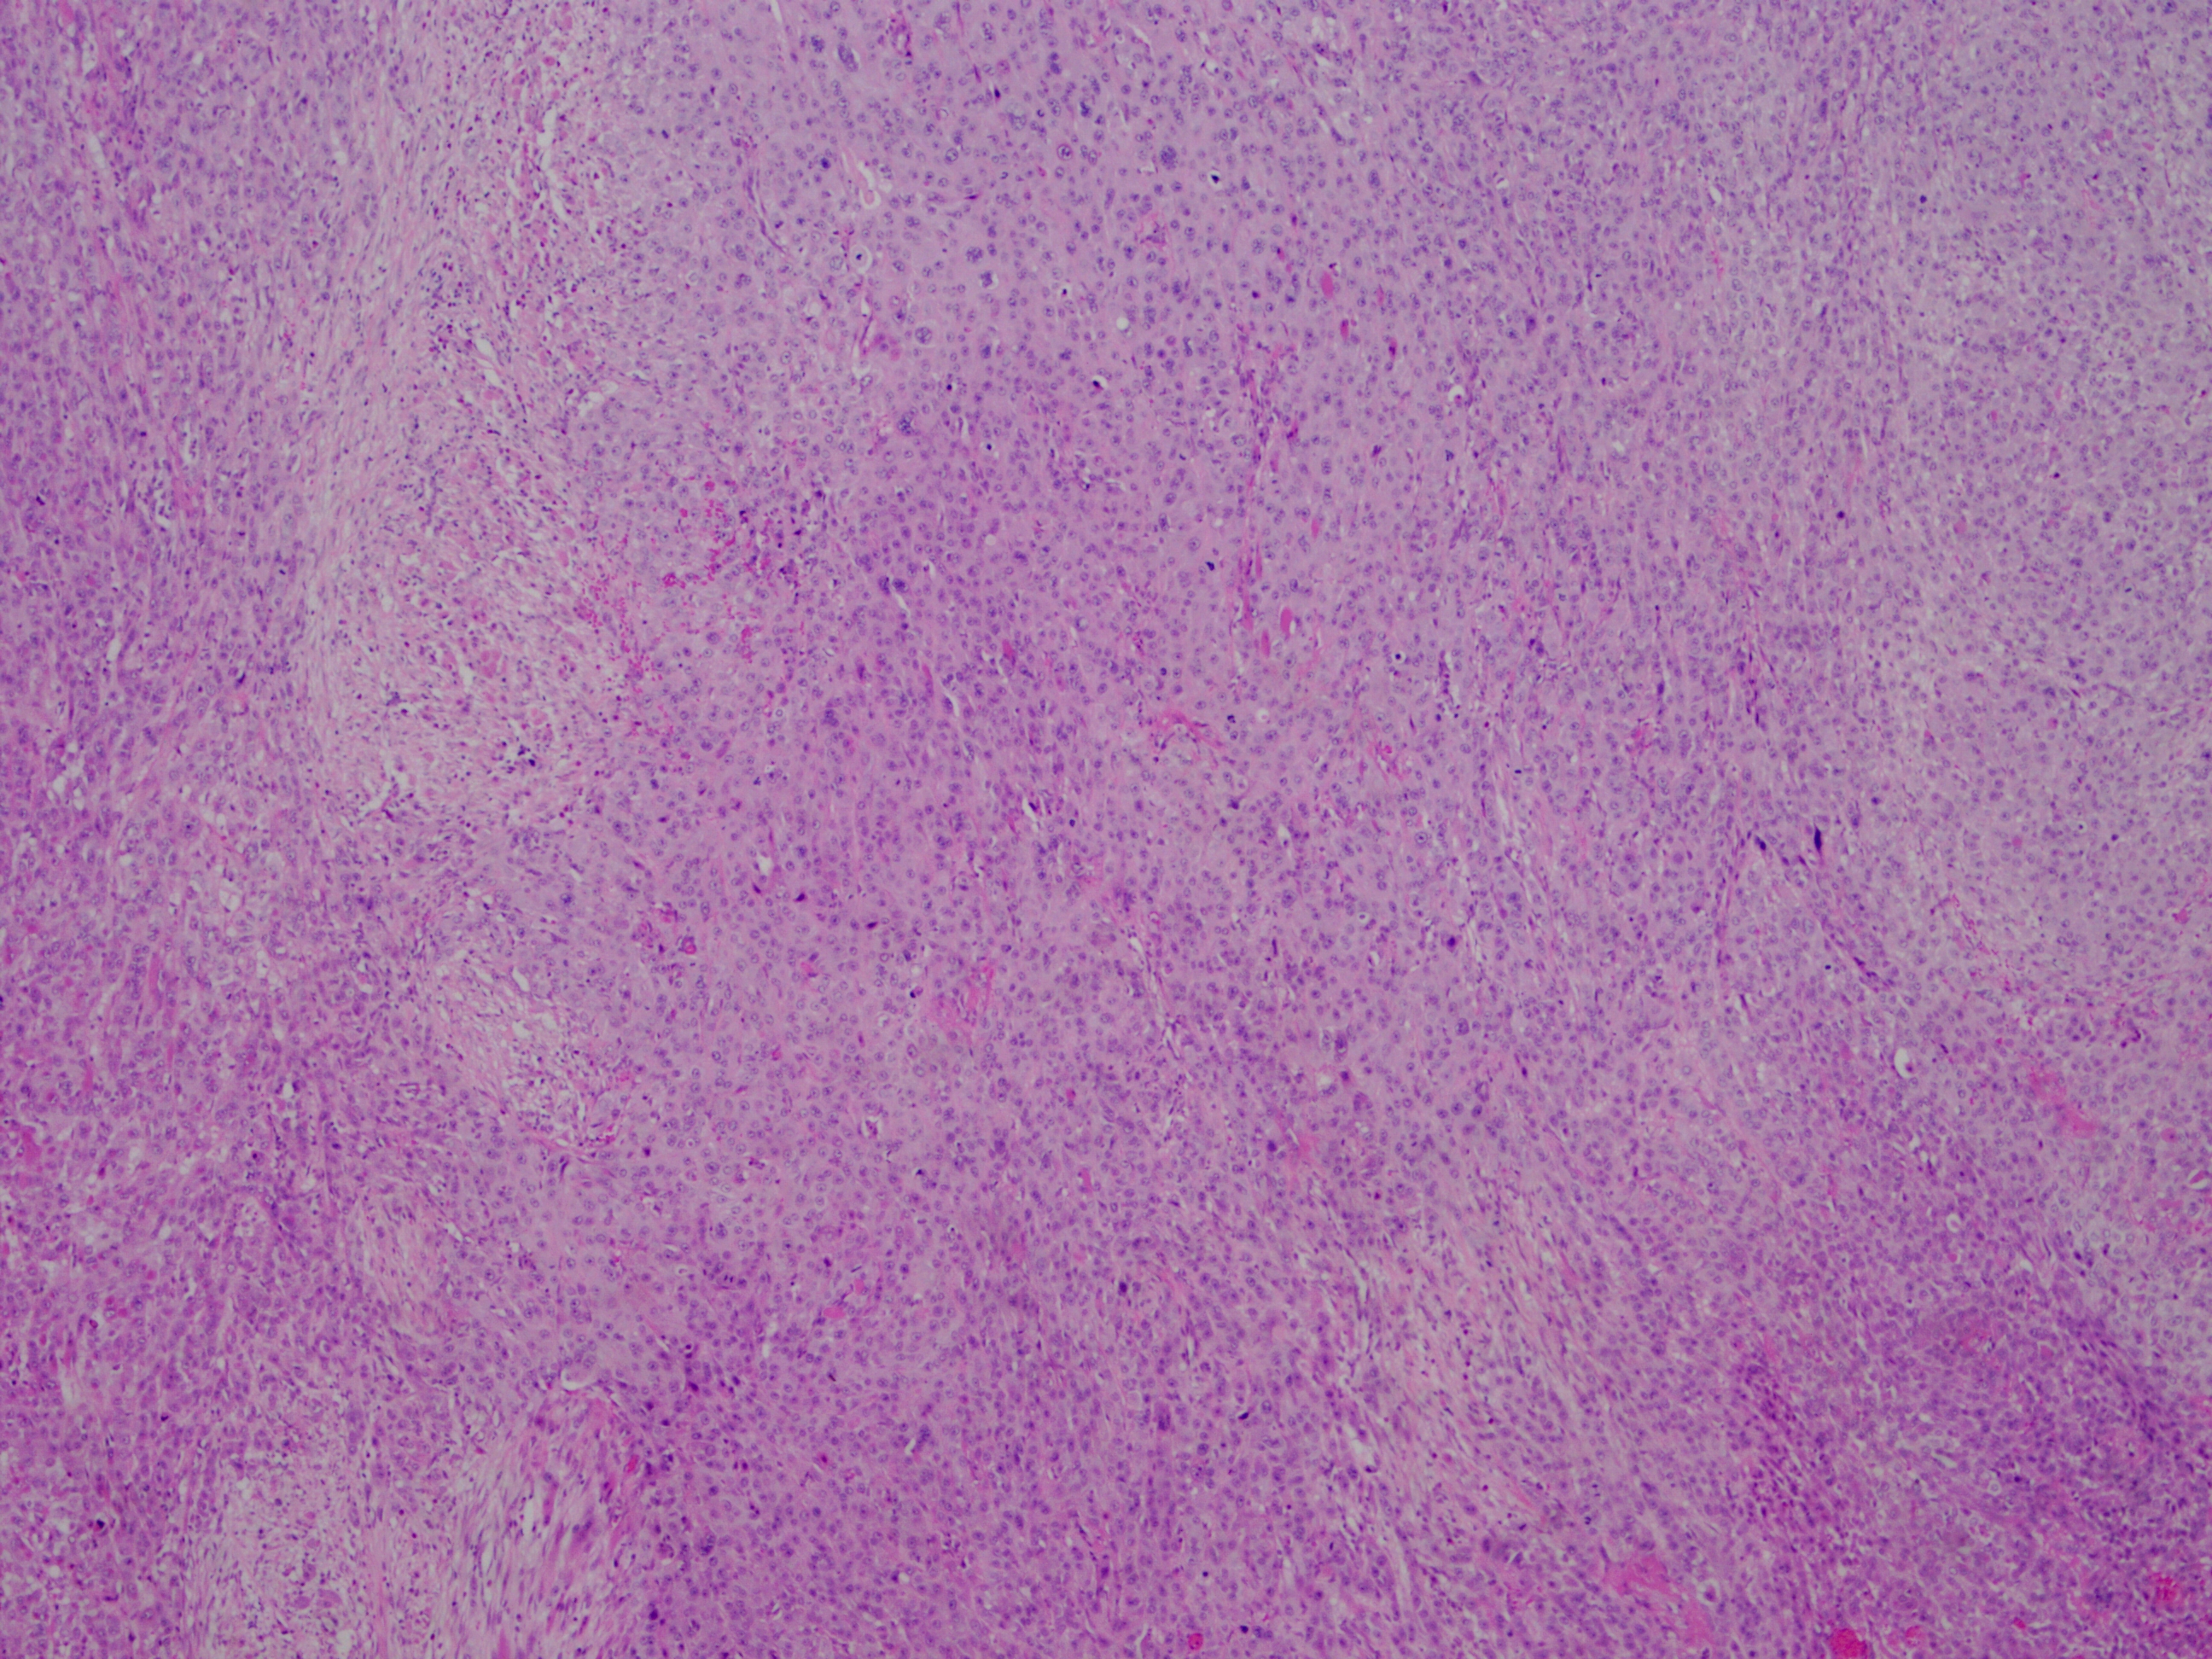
(H&E, total magnification 40×)
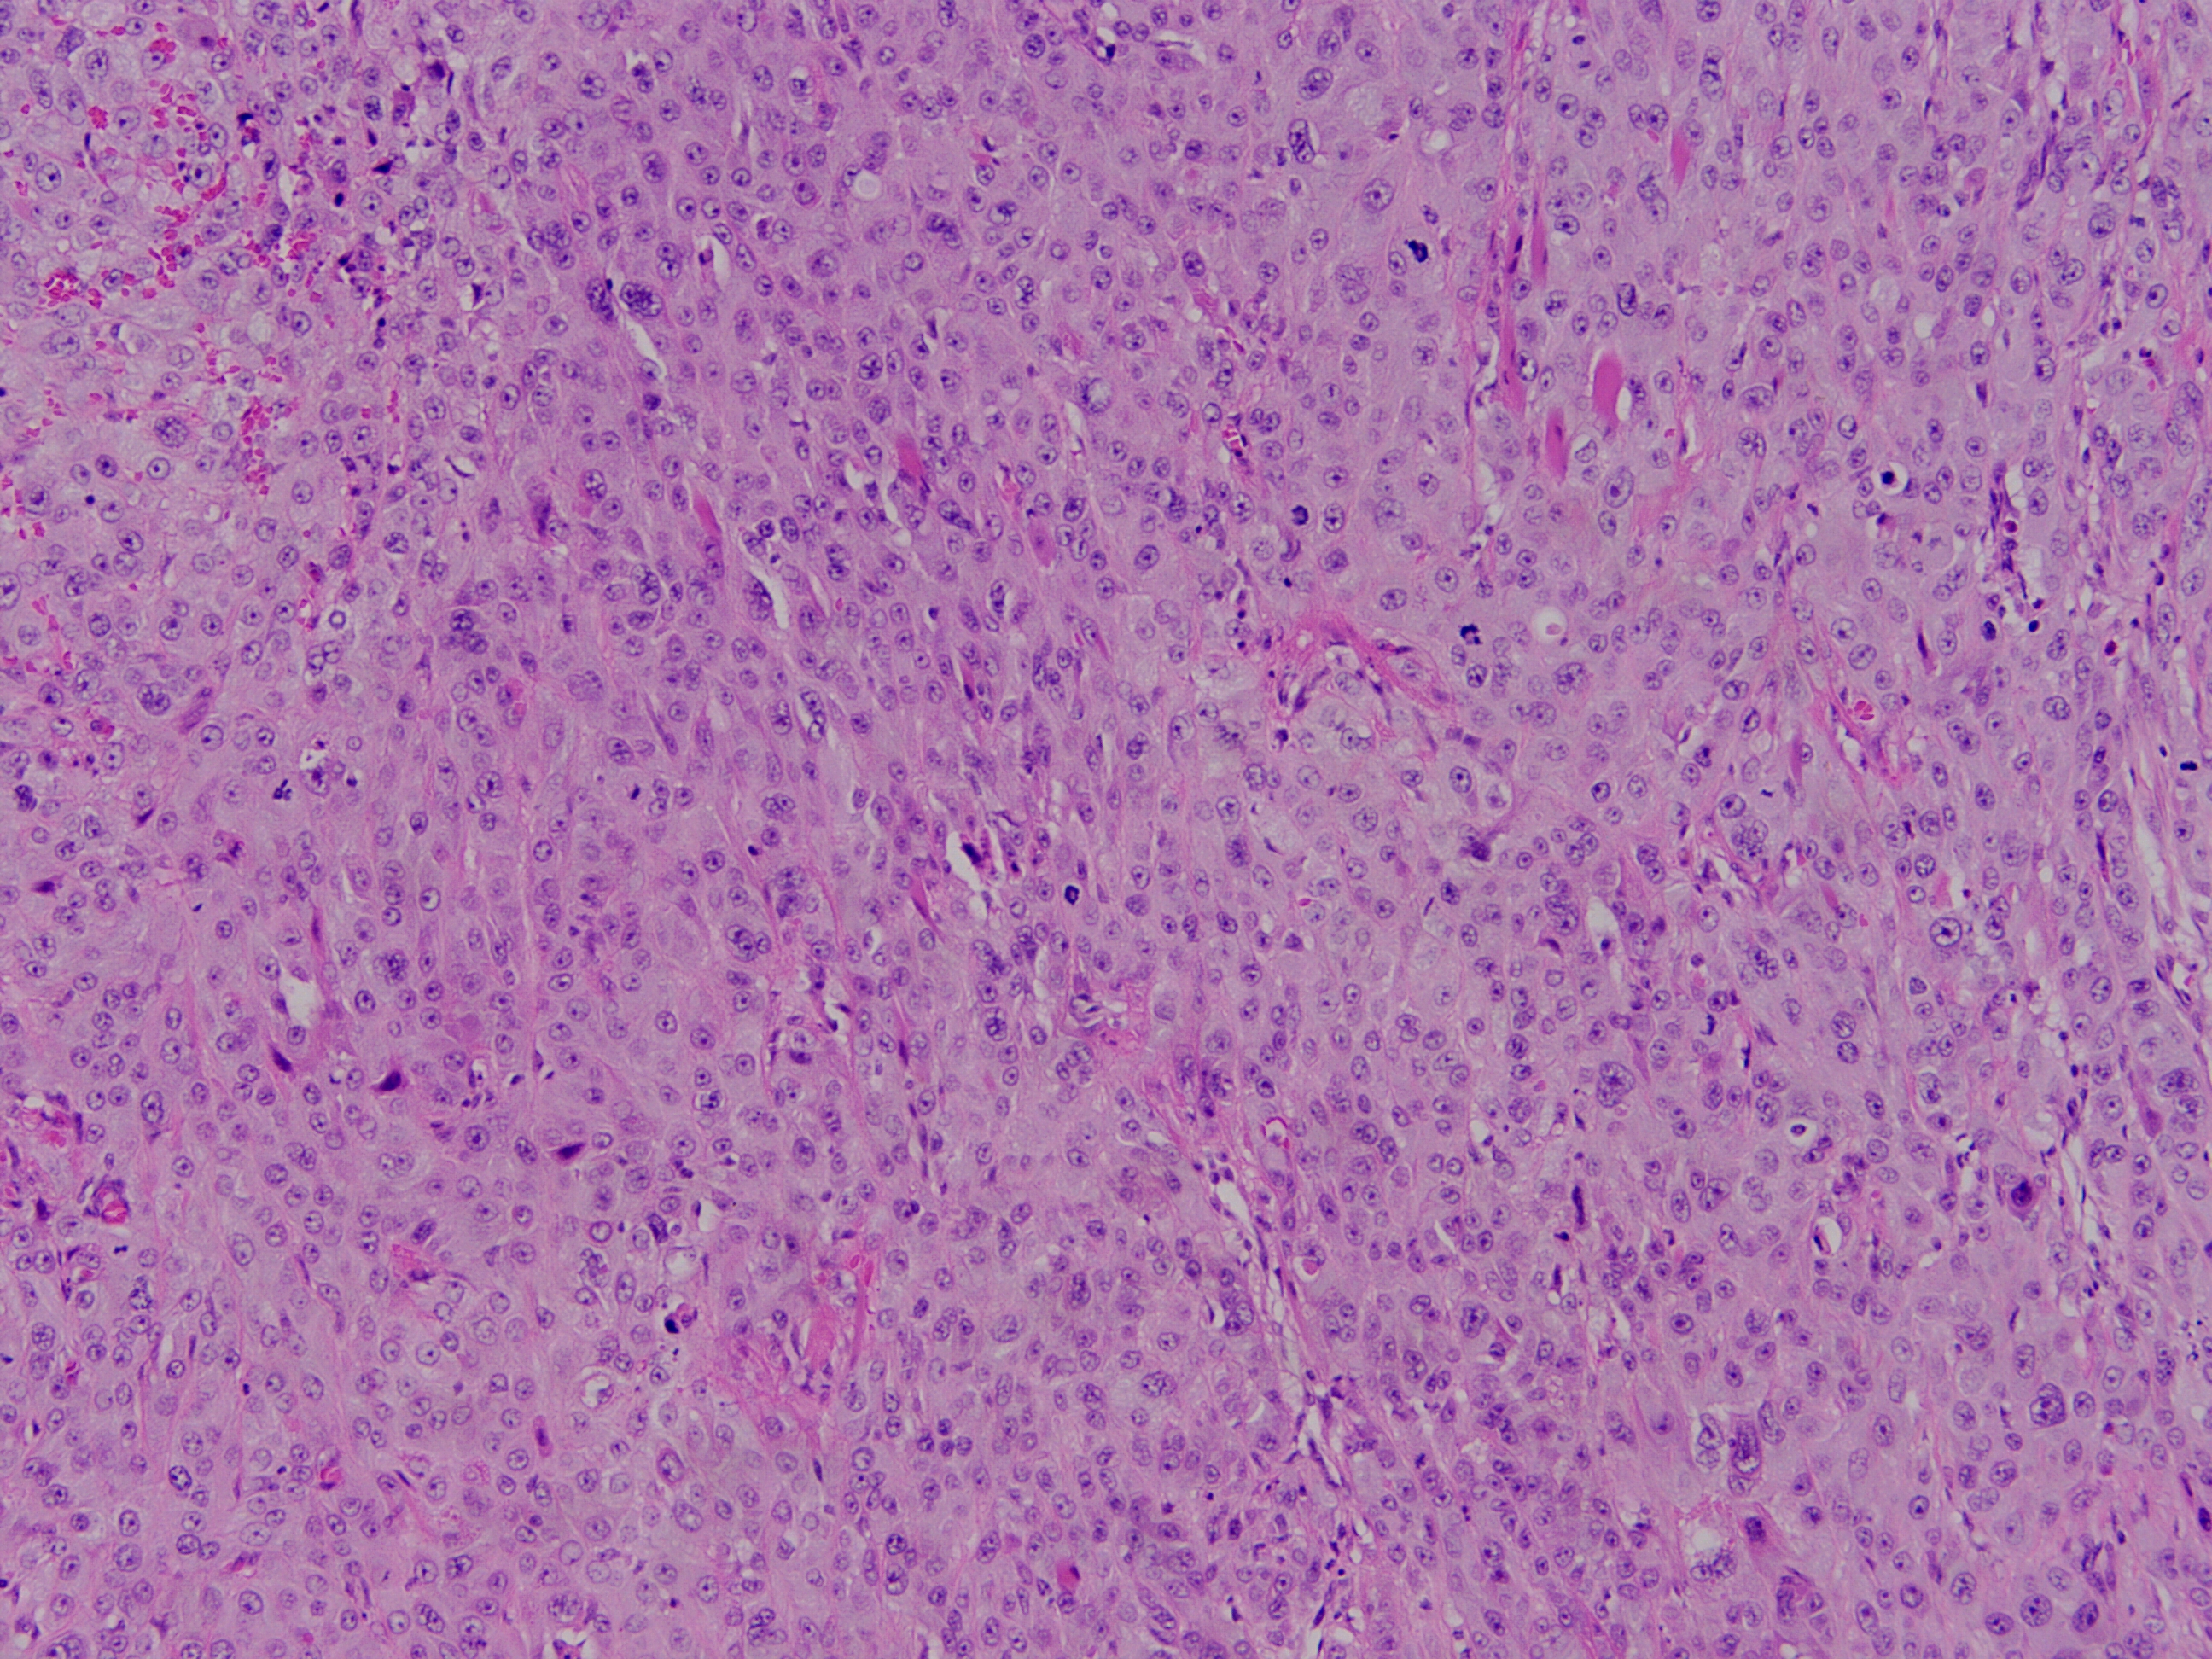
(H&E, total magnification 100×)
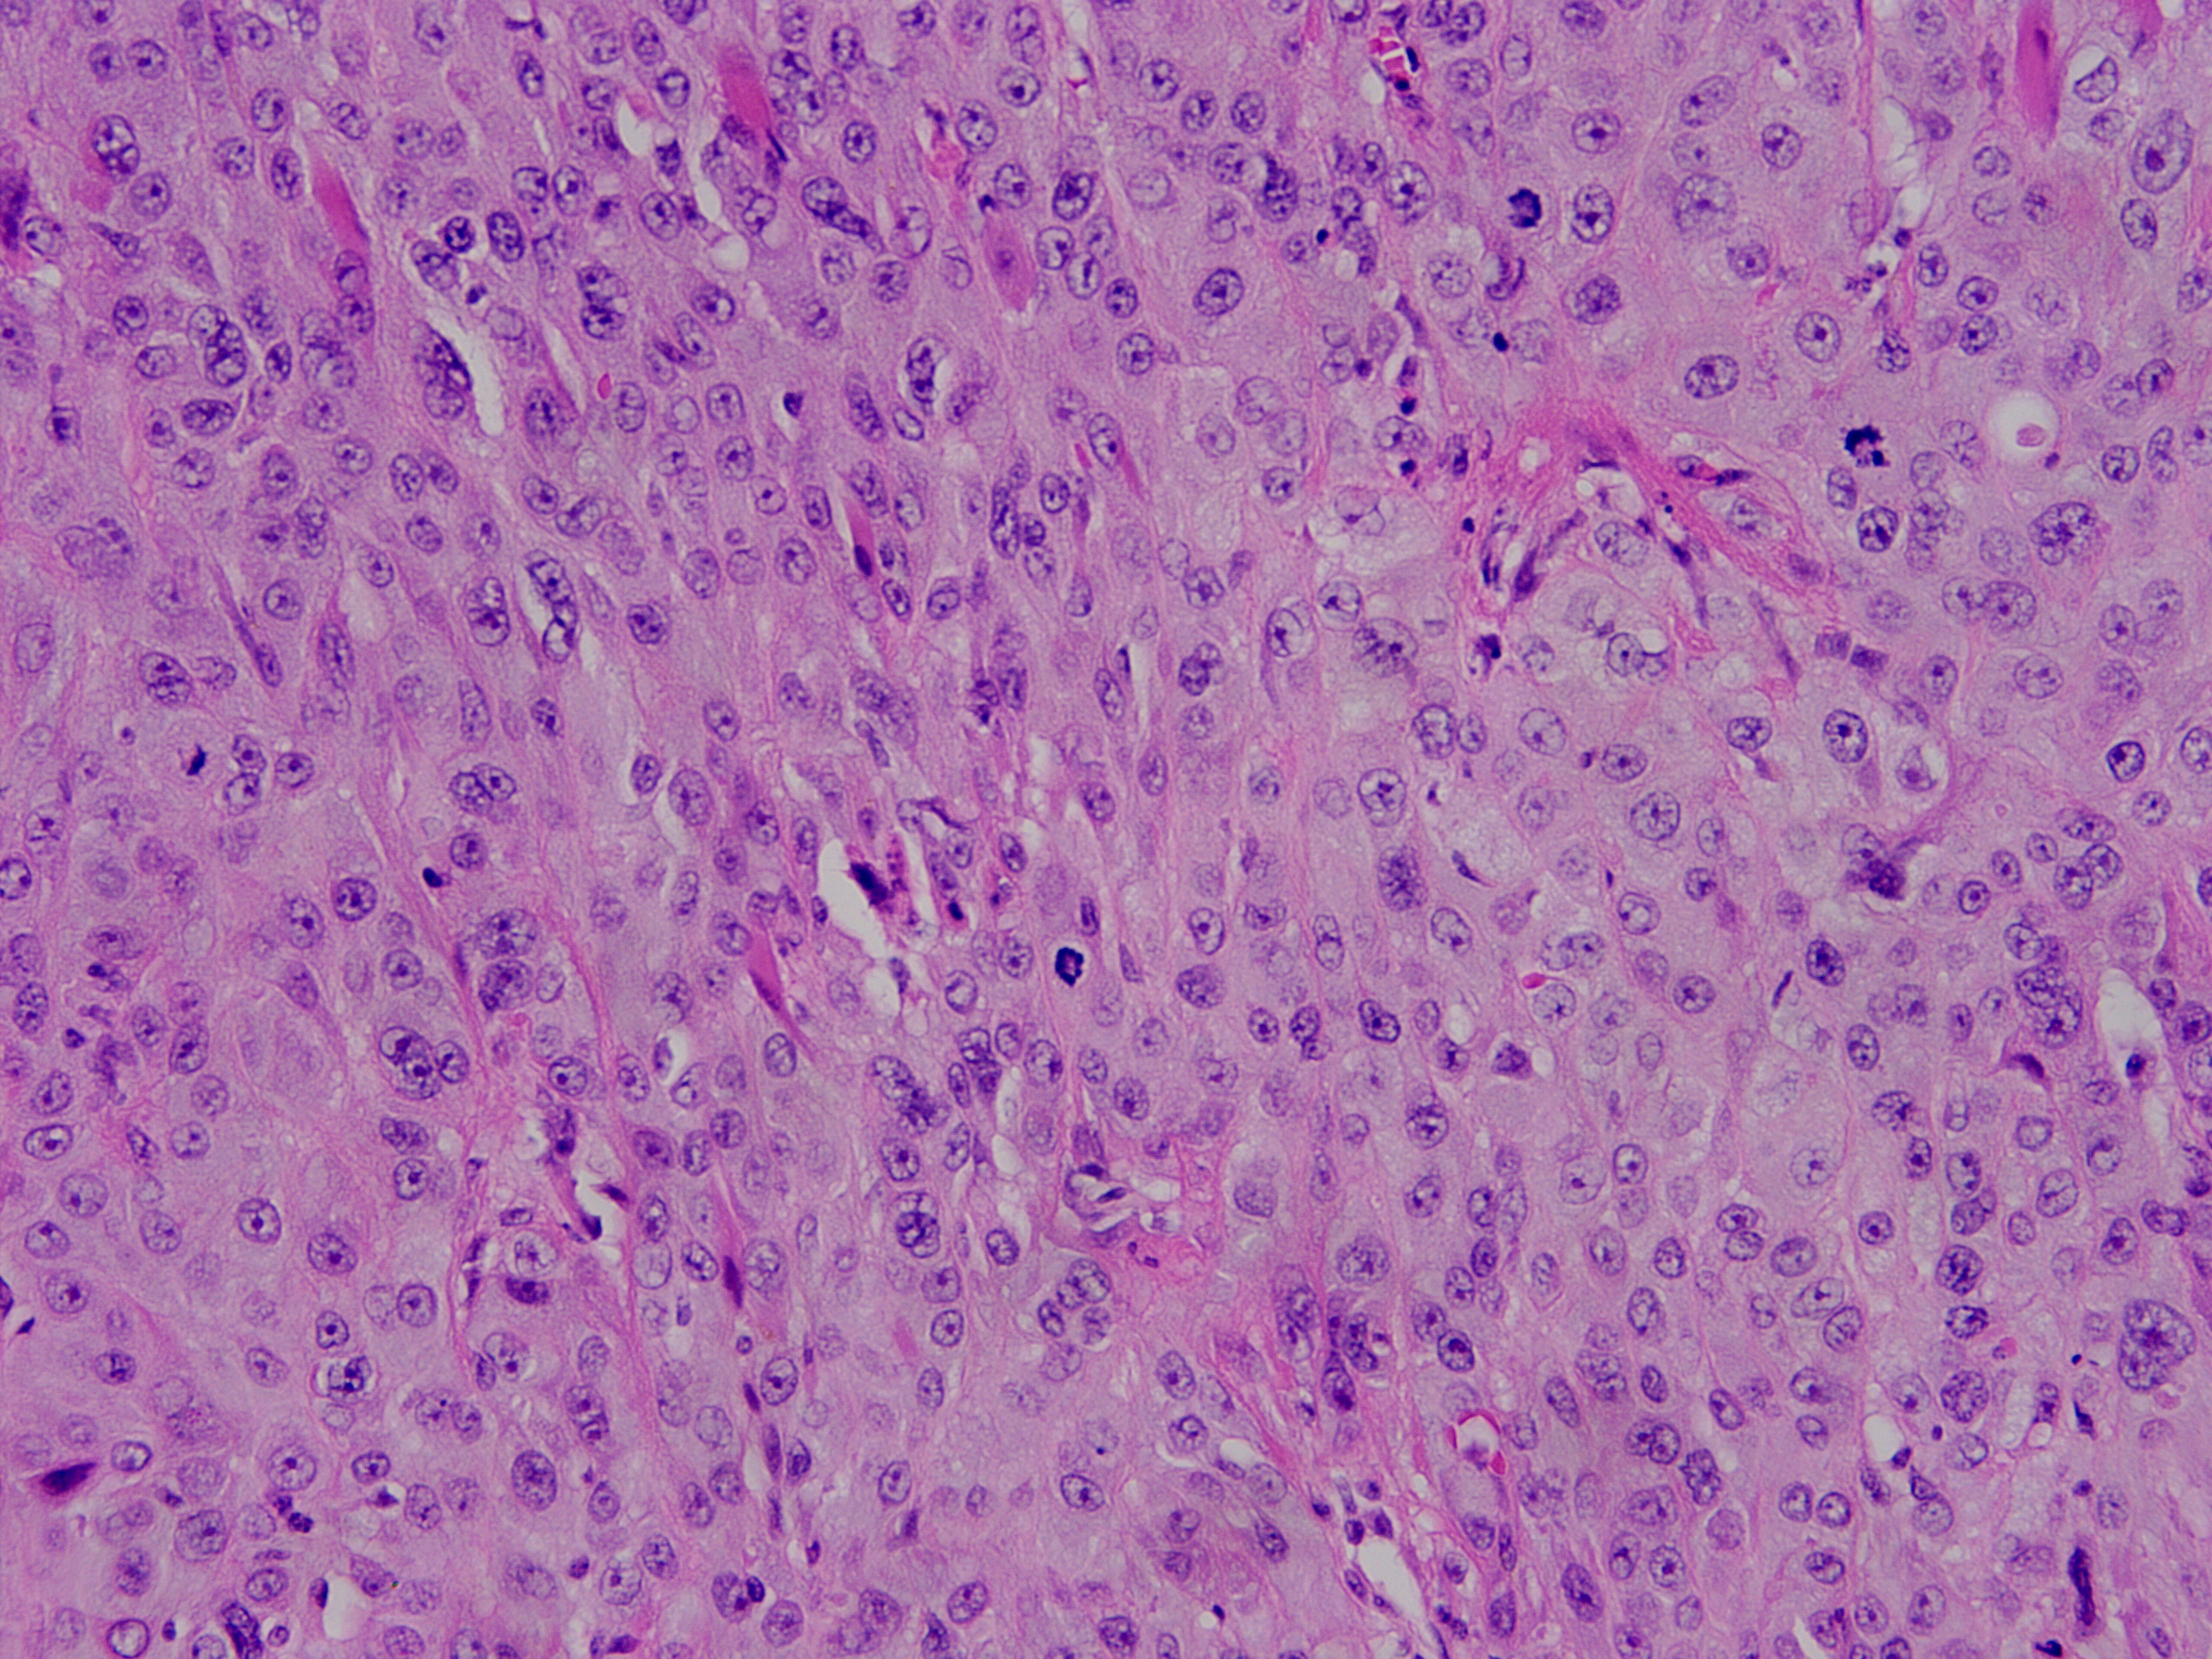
(H&E, total magnification 200×)
Light microscopy, hematoxylin and eosin stain, tissue from the tongue. In view is the core of the tumor.
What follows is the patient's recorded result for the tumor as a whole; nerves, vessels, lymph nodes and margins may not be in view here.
The diagnosis is poorly differentiated squamous cell carcinoma of the tongue. Recorded findings include perineural invasion and metastasis to head and neck lymph nodes. There is no record of vascular invasion. The resection margin was recorded as clear of tumor.